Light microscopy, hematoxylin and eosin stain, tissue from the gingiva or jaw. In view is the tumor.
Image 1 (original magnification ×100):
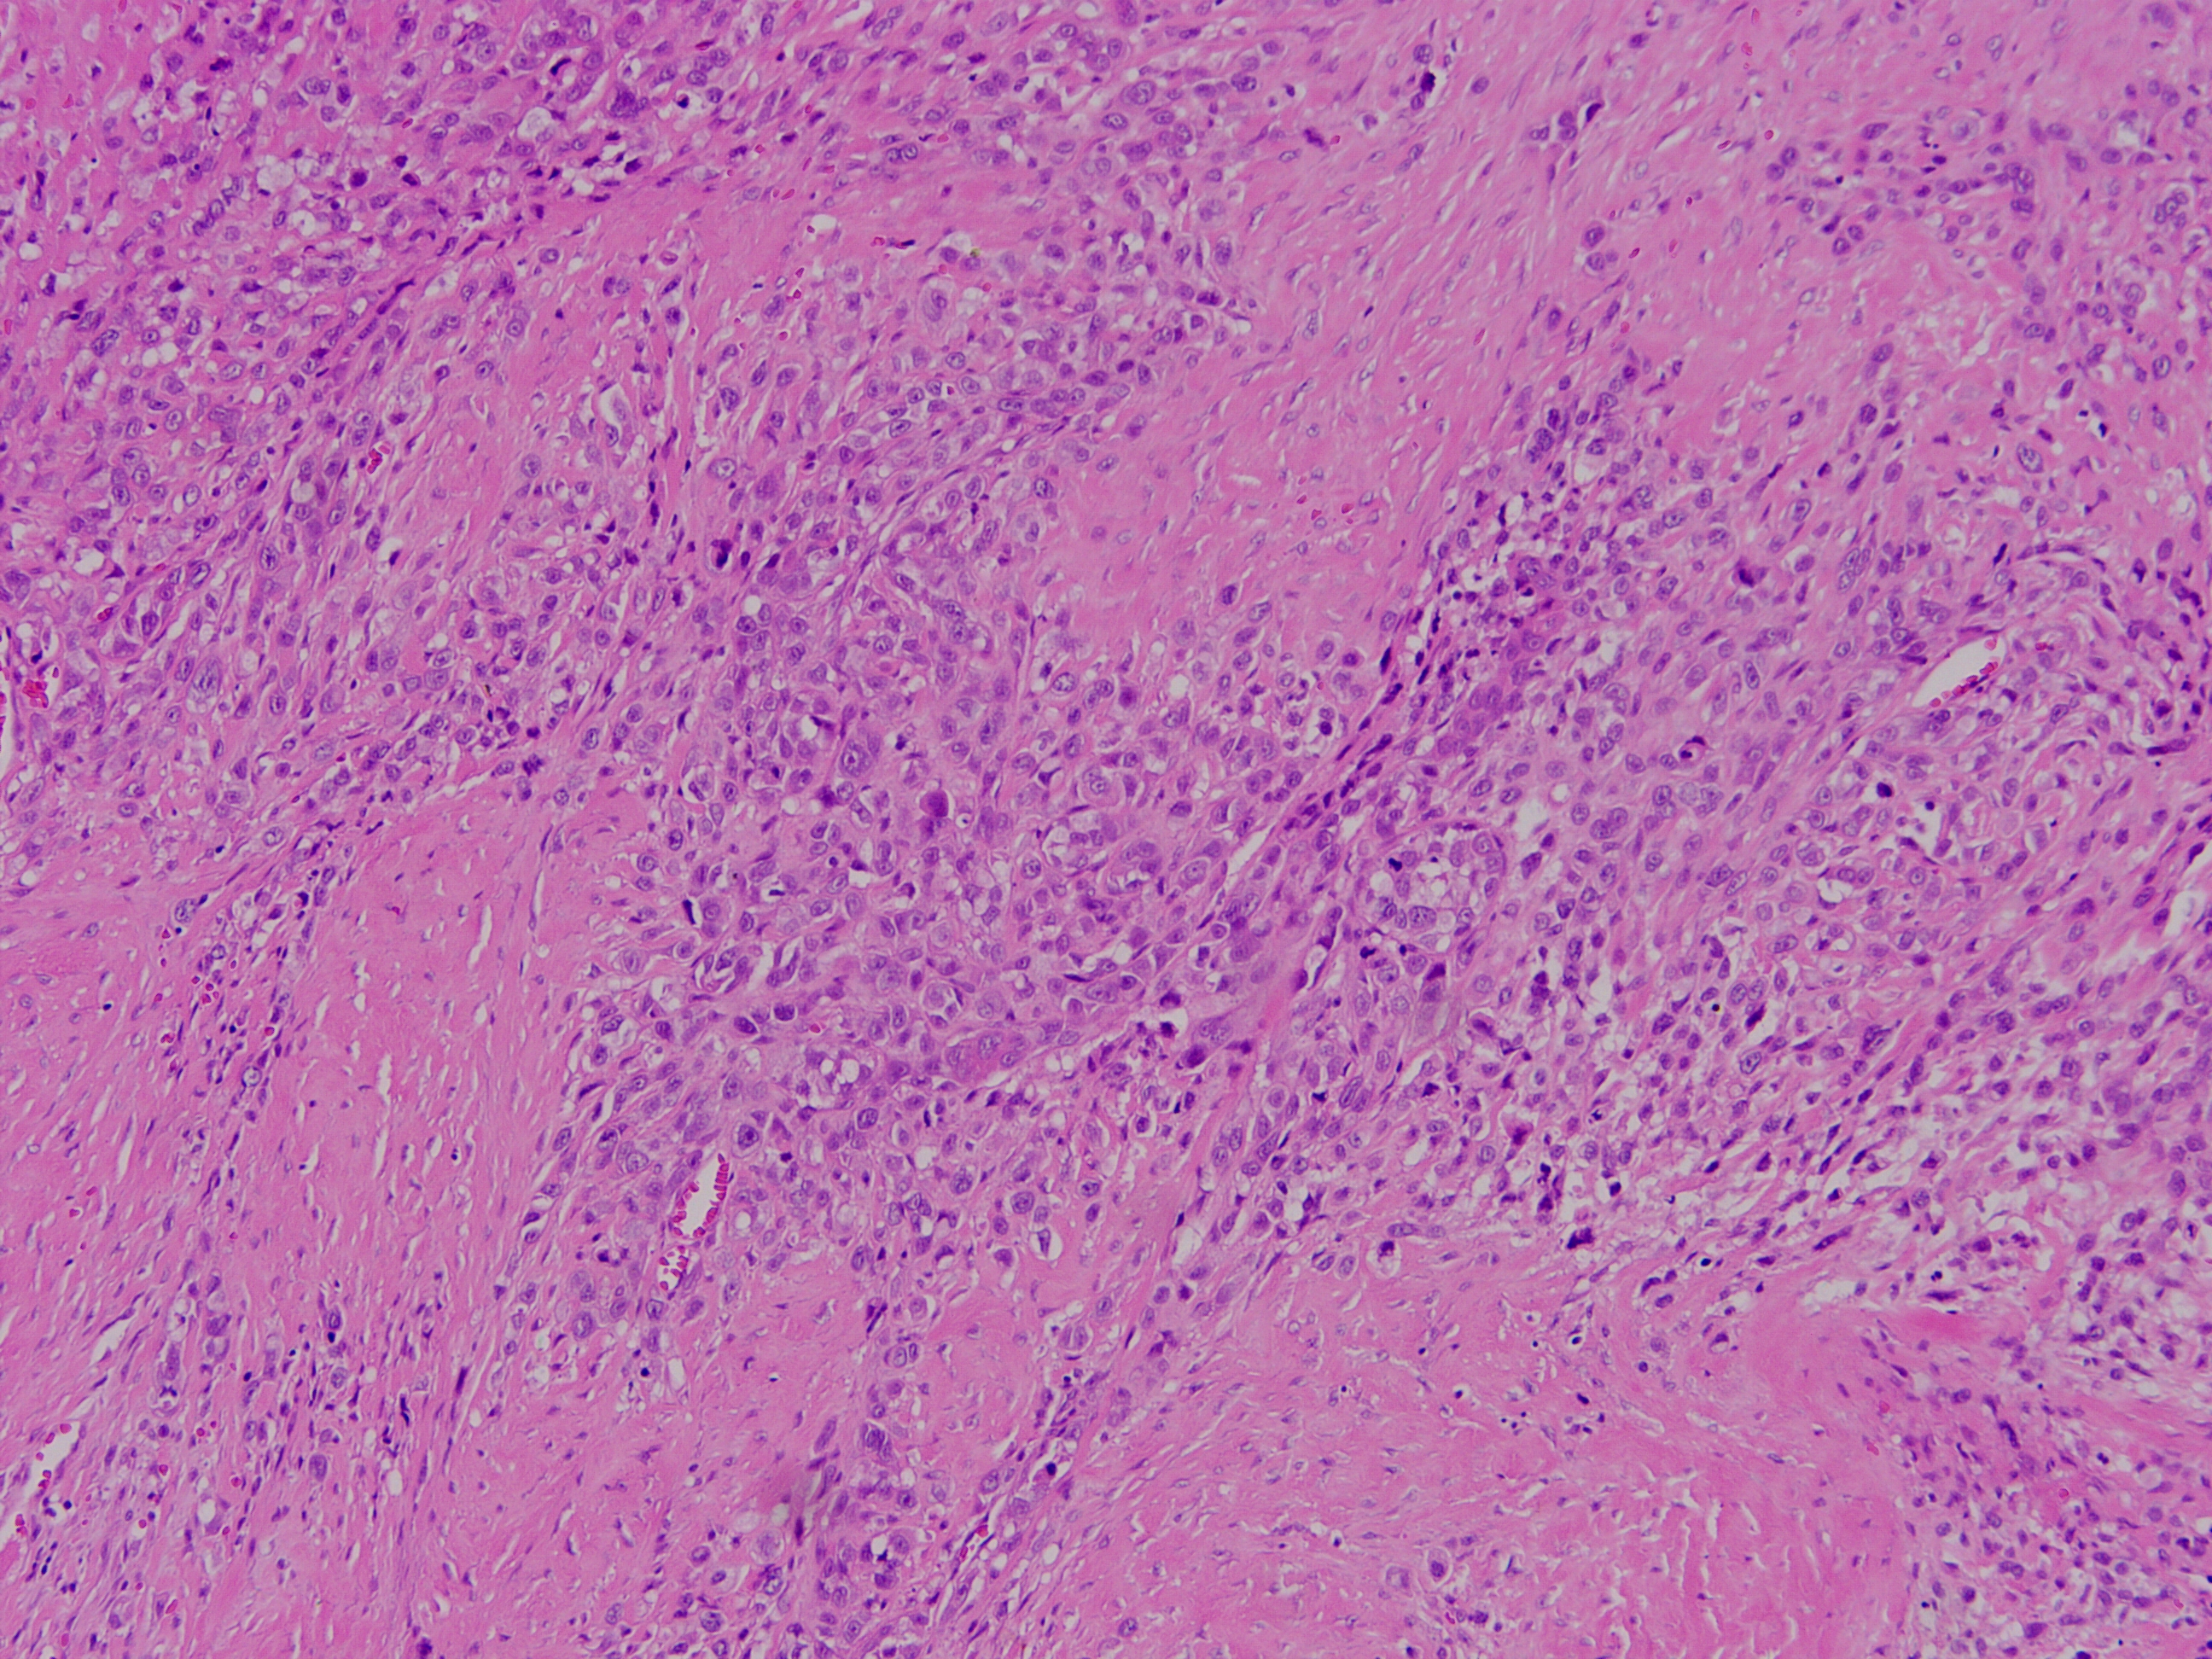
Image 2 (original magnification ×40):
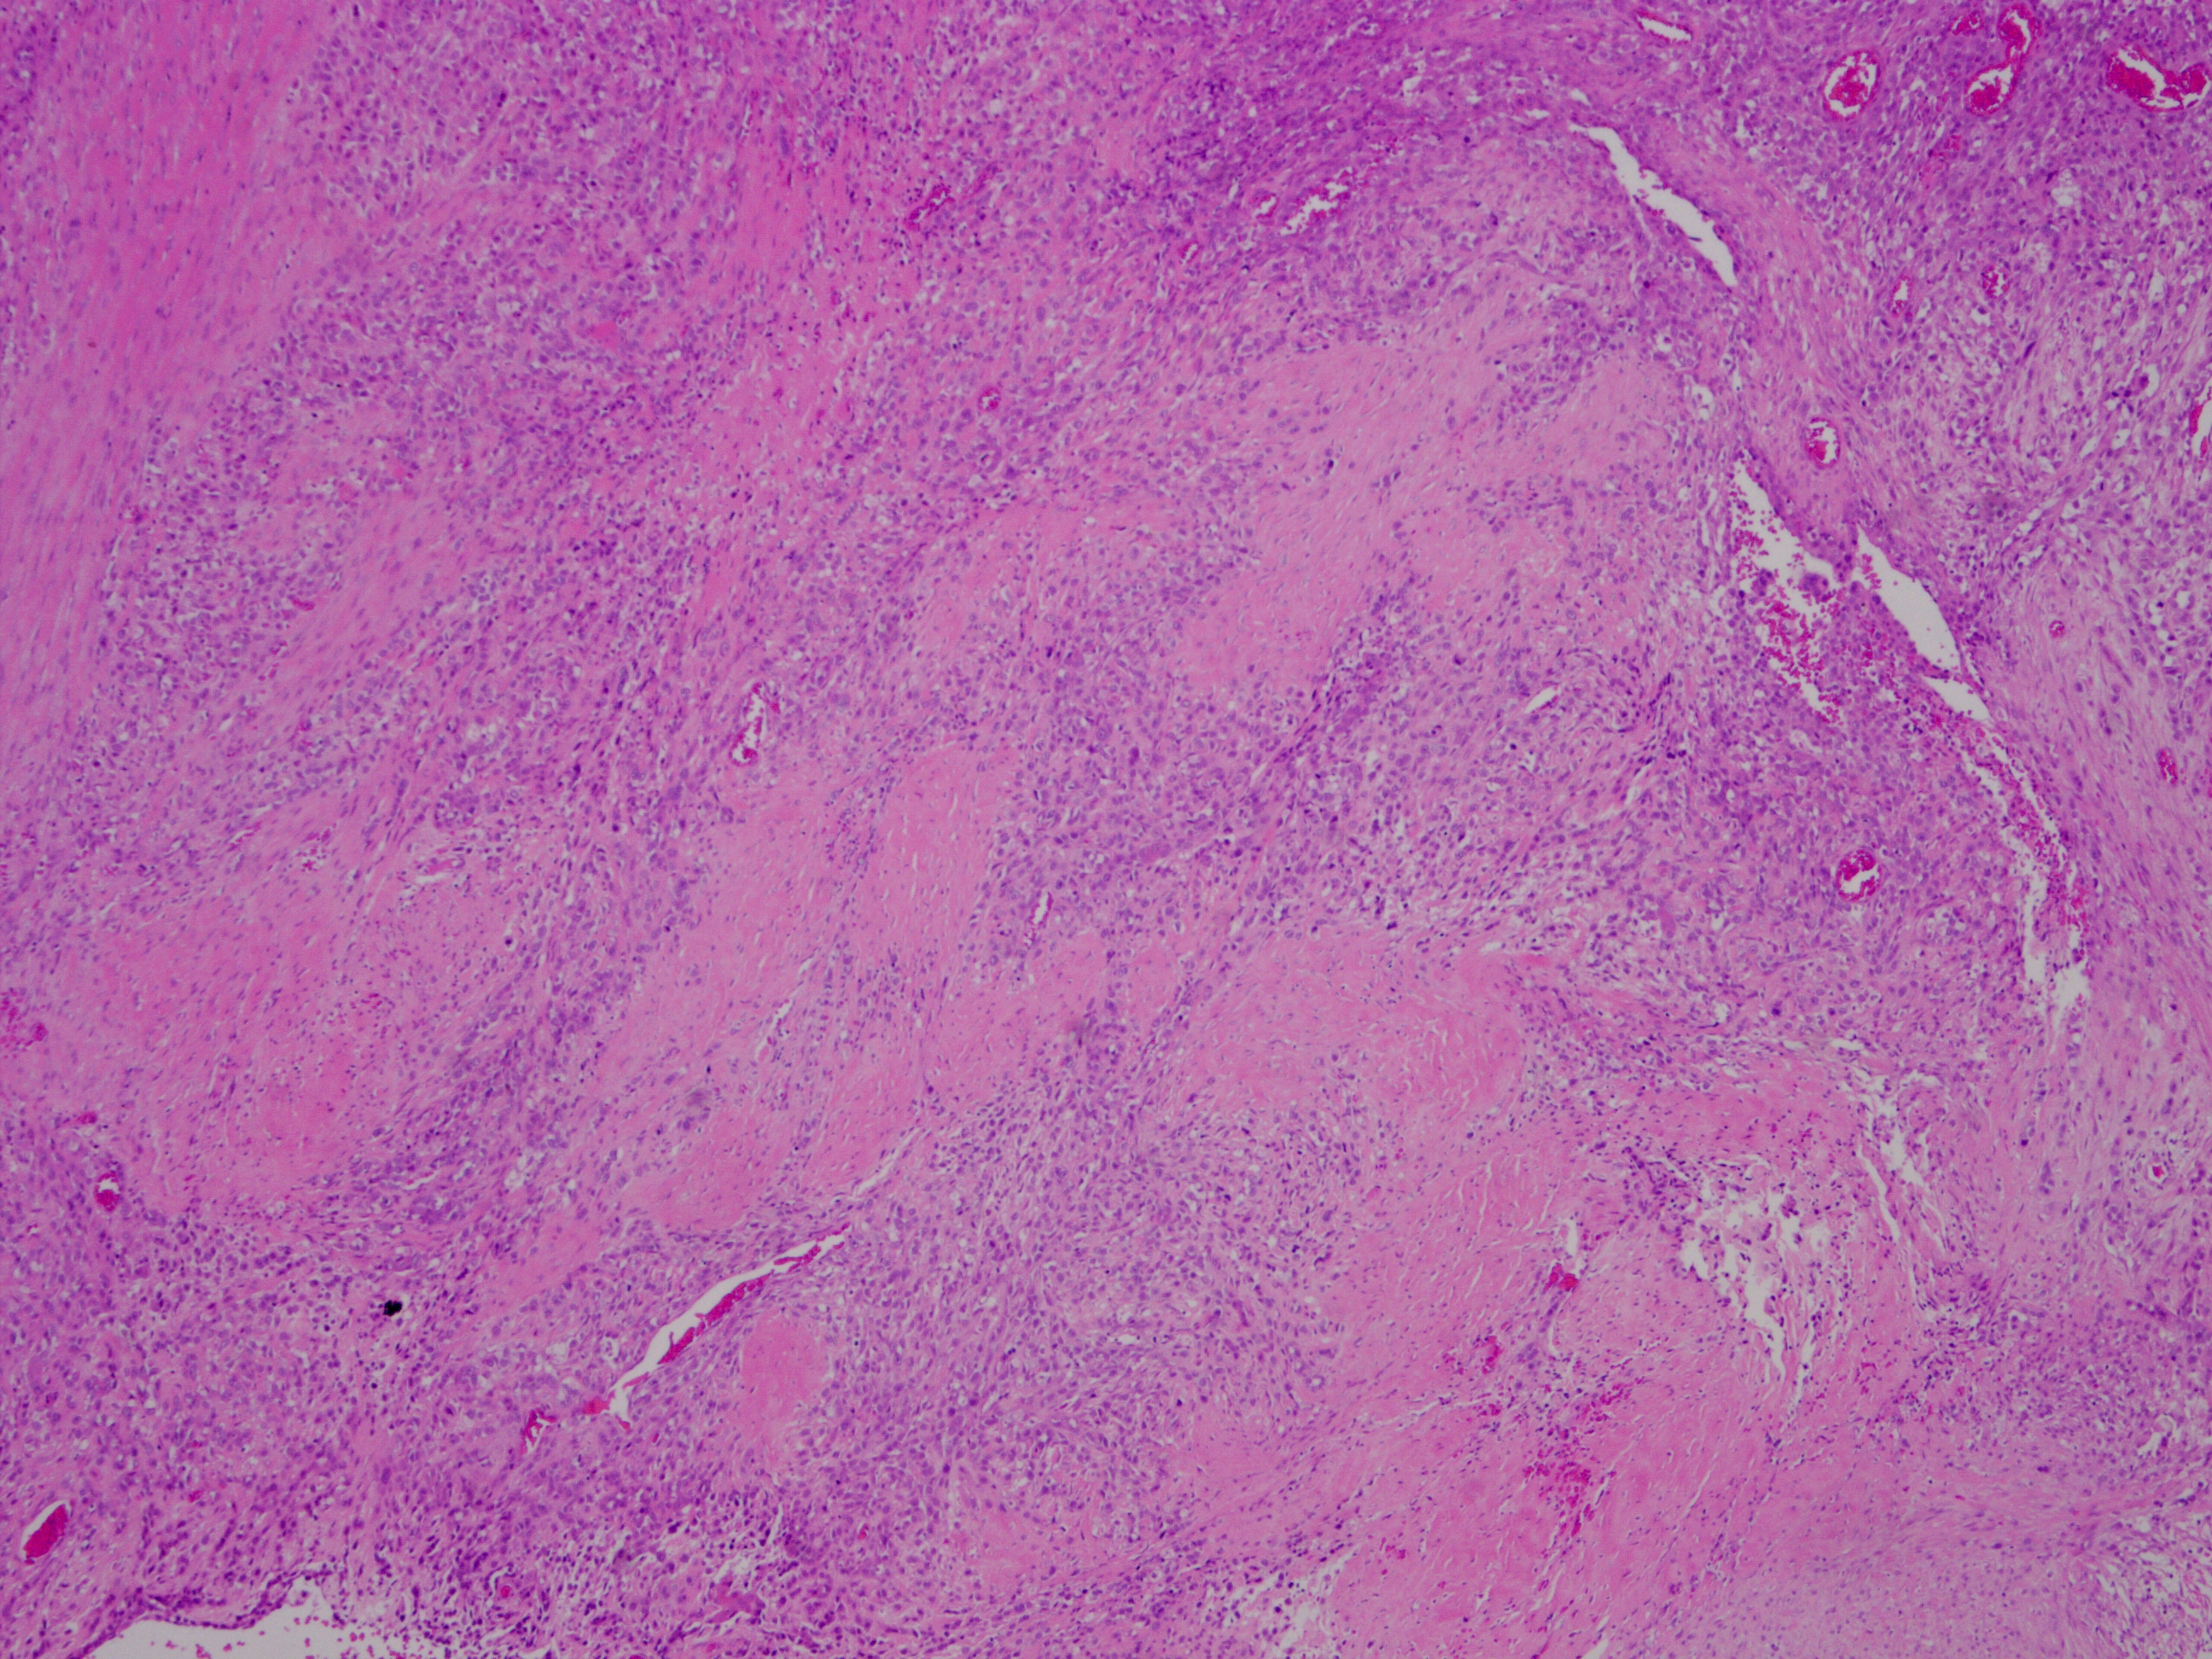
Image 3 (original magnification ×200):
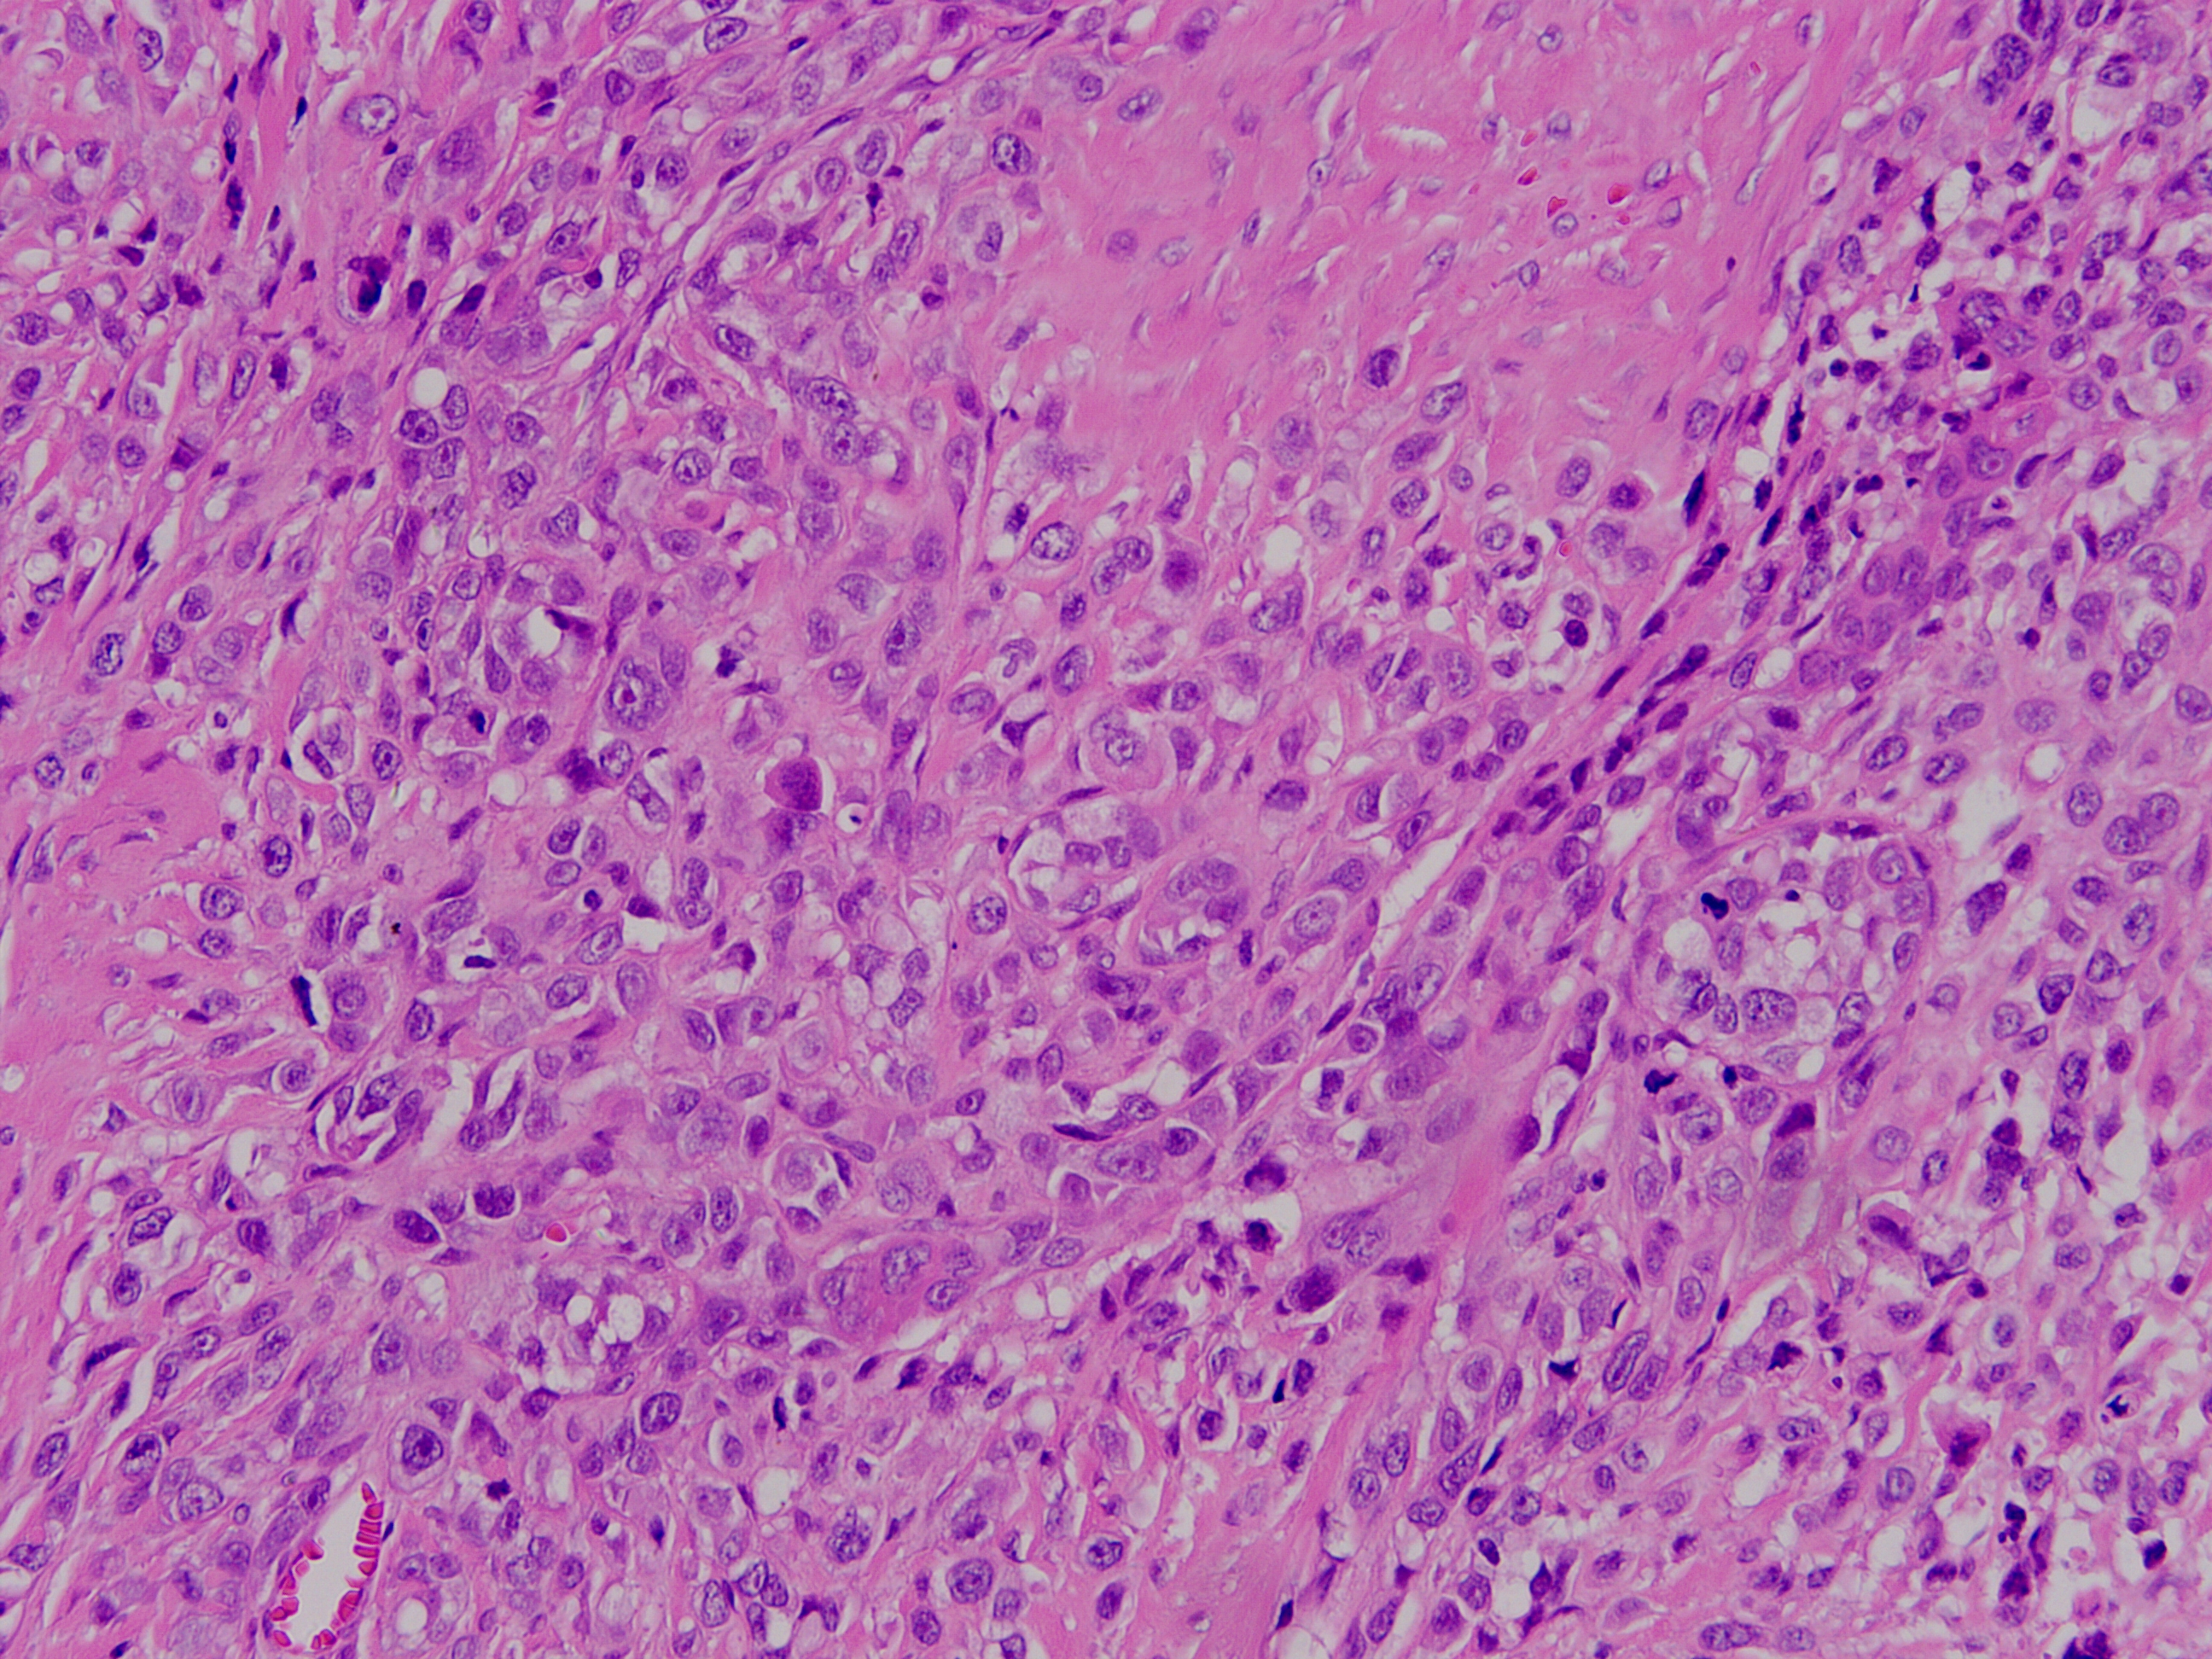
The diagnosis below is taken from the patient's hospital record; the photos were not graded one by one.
{
  "diagnosis": "squamous cell carcinoma",
  "differentiation": "poorly differentiated"
}